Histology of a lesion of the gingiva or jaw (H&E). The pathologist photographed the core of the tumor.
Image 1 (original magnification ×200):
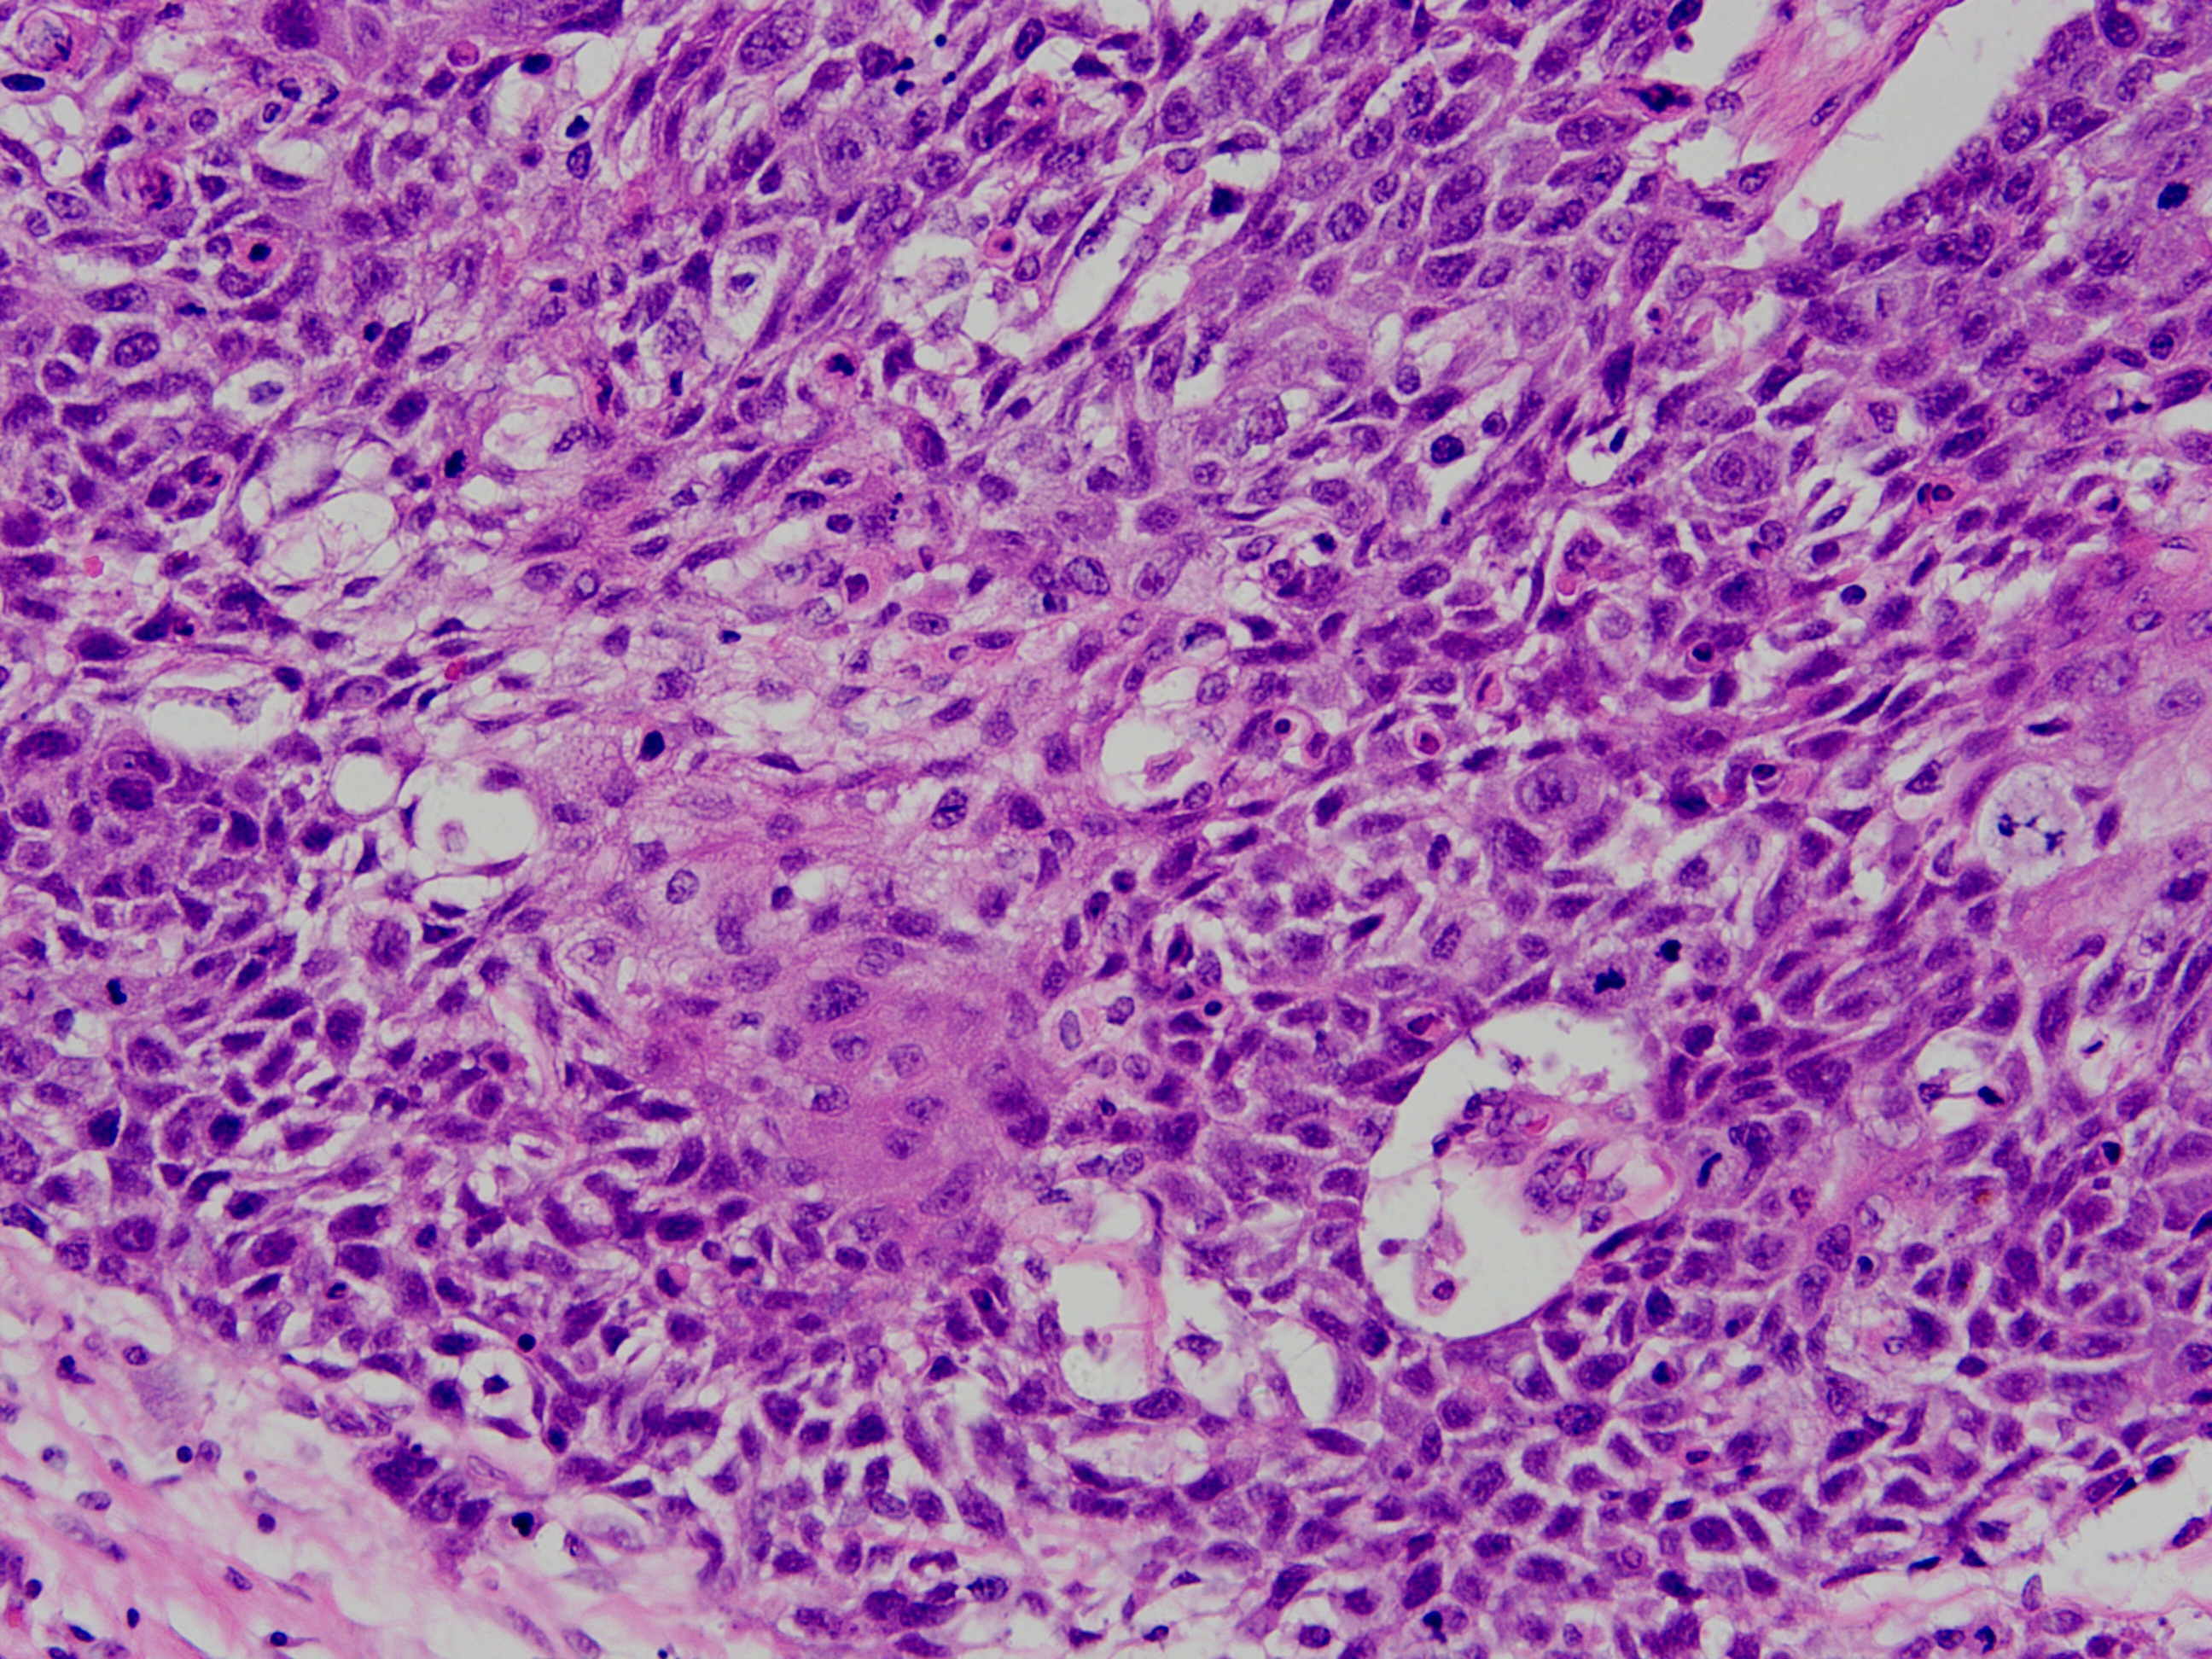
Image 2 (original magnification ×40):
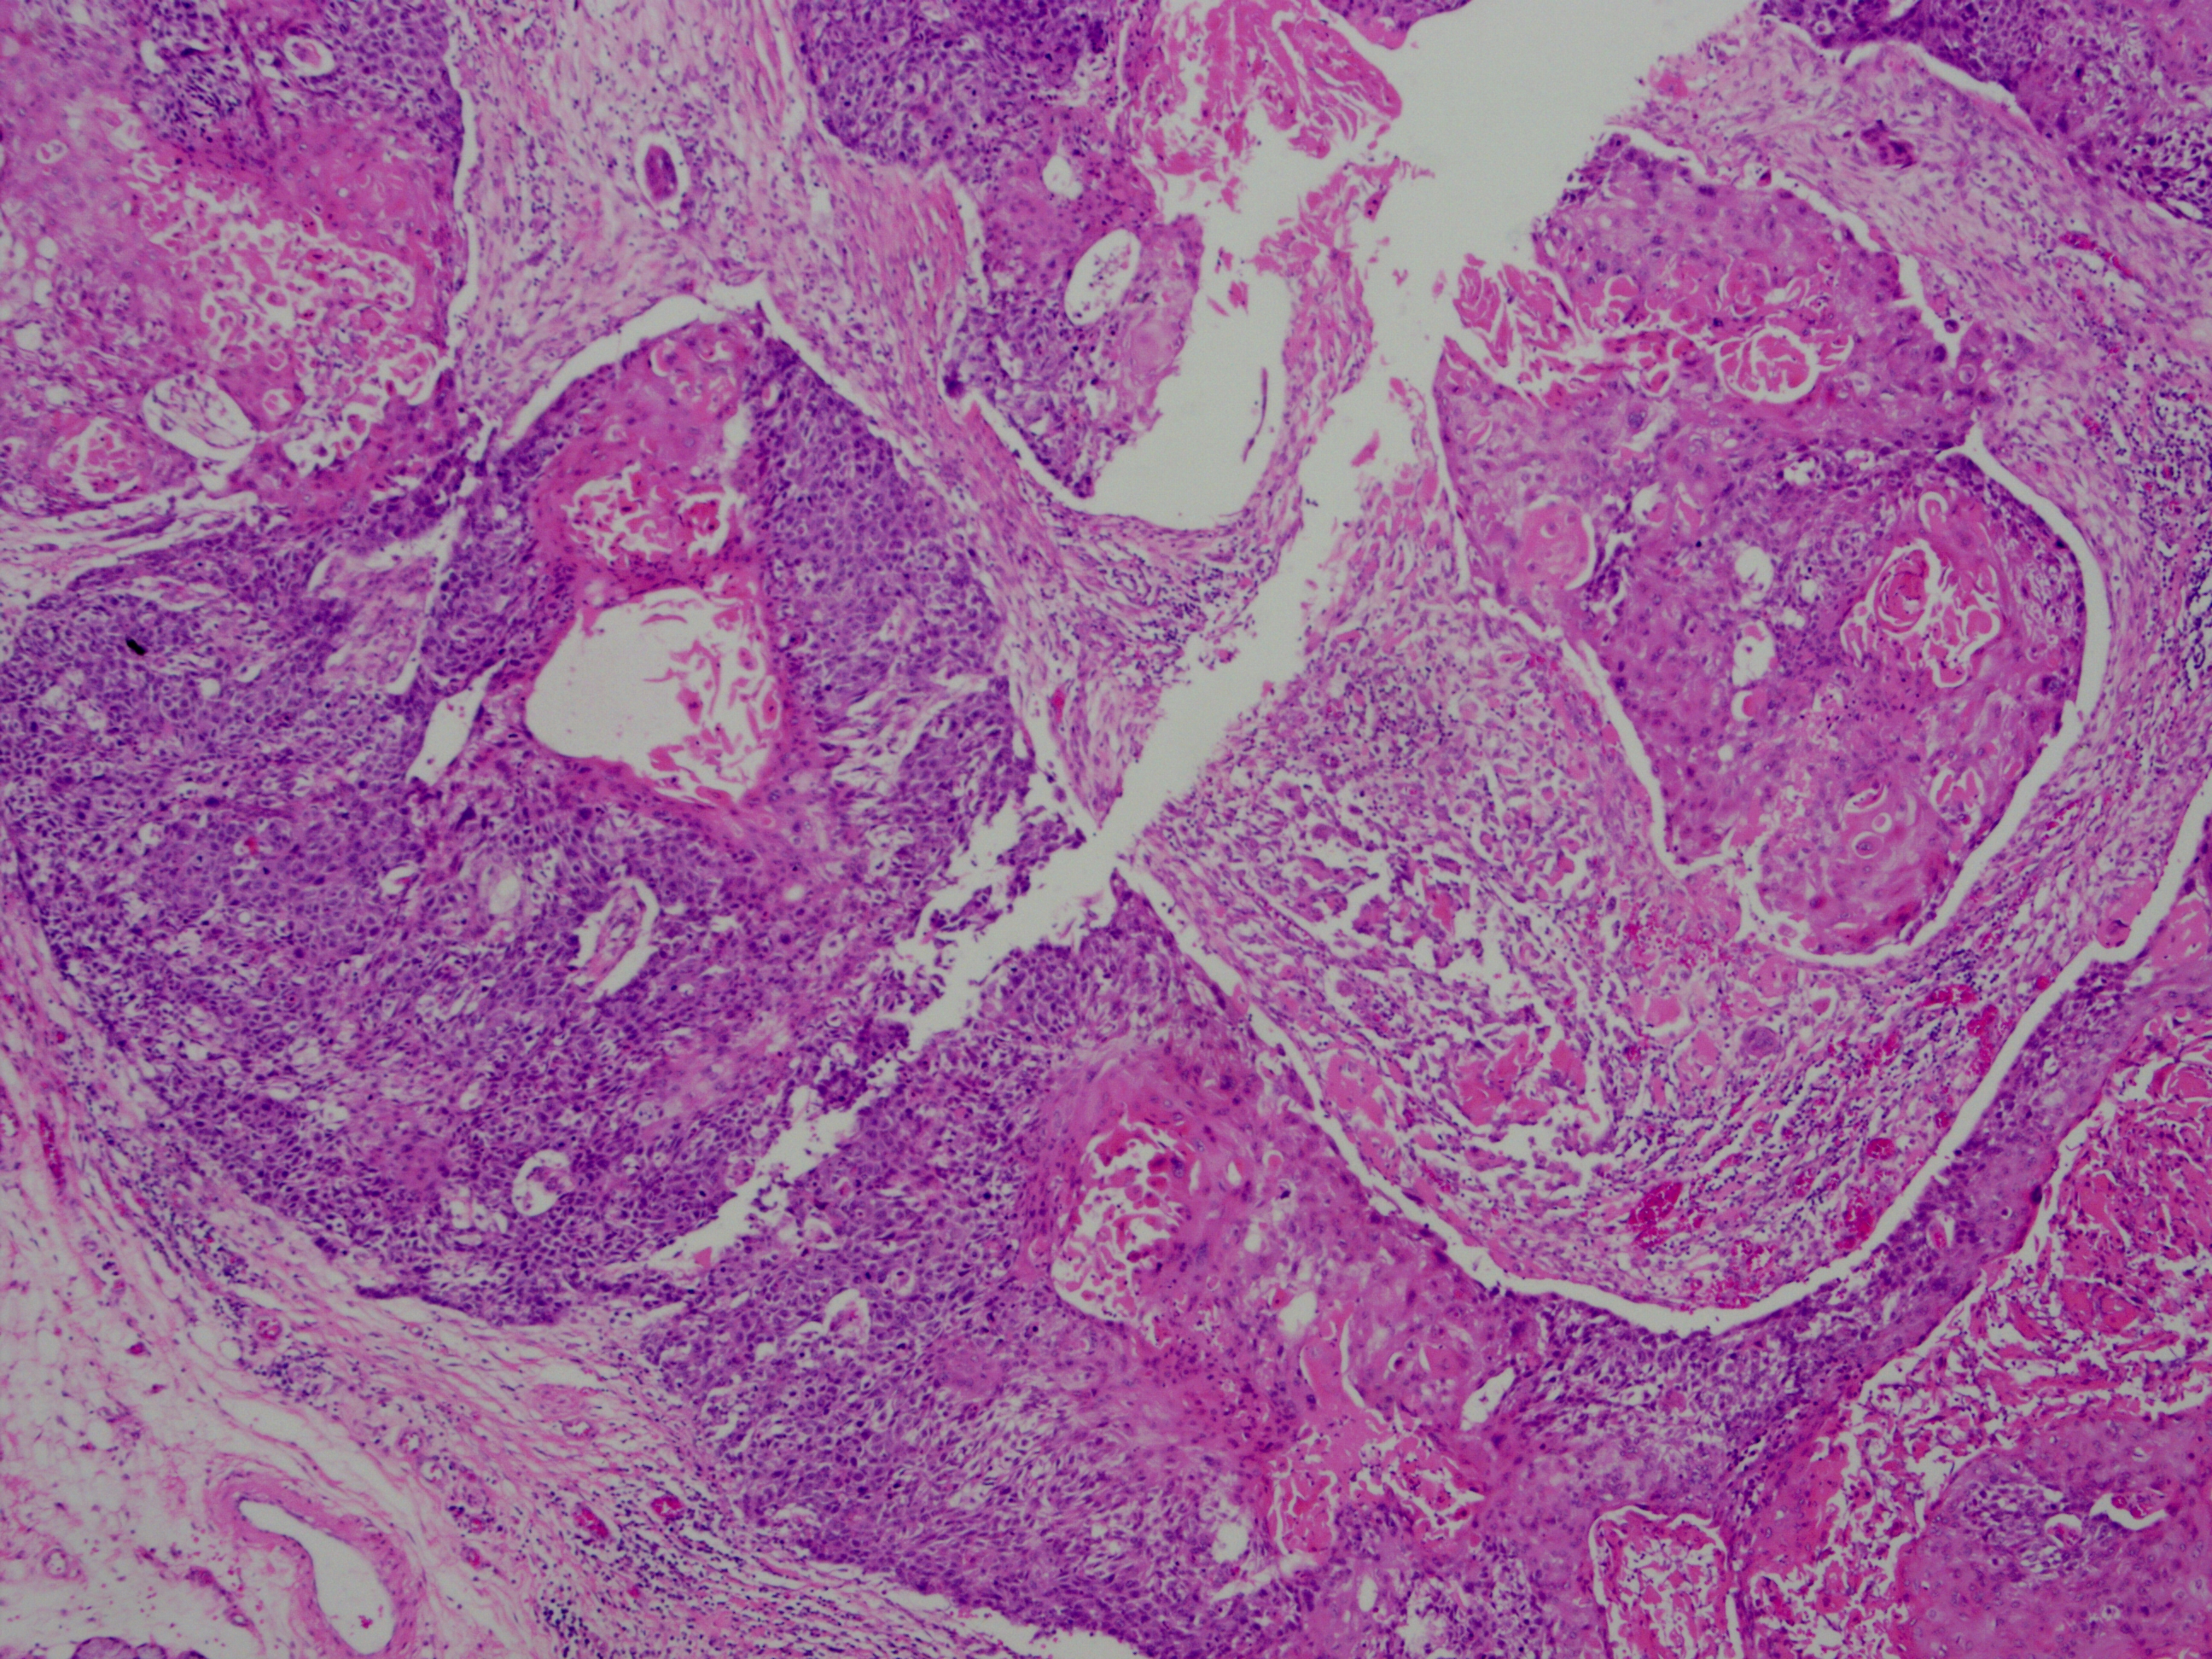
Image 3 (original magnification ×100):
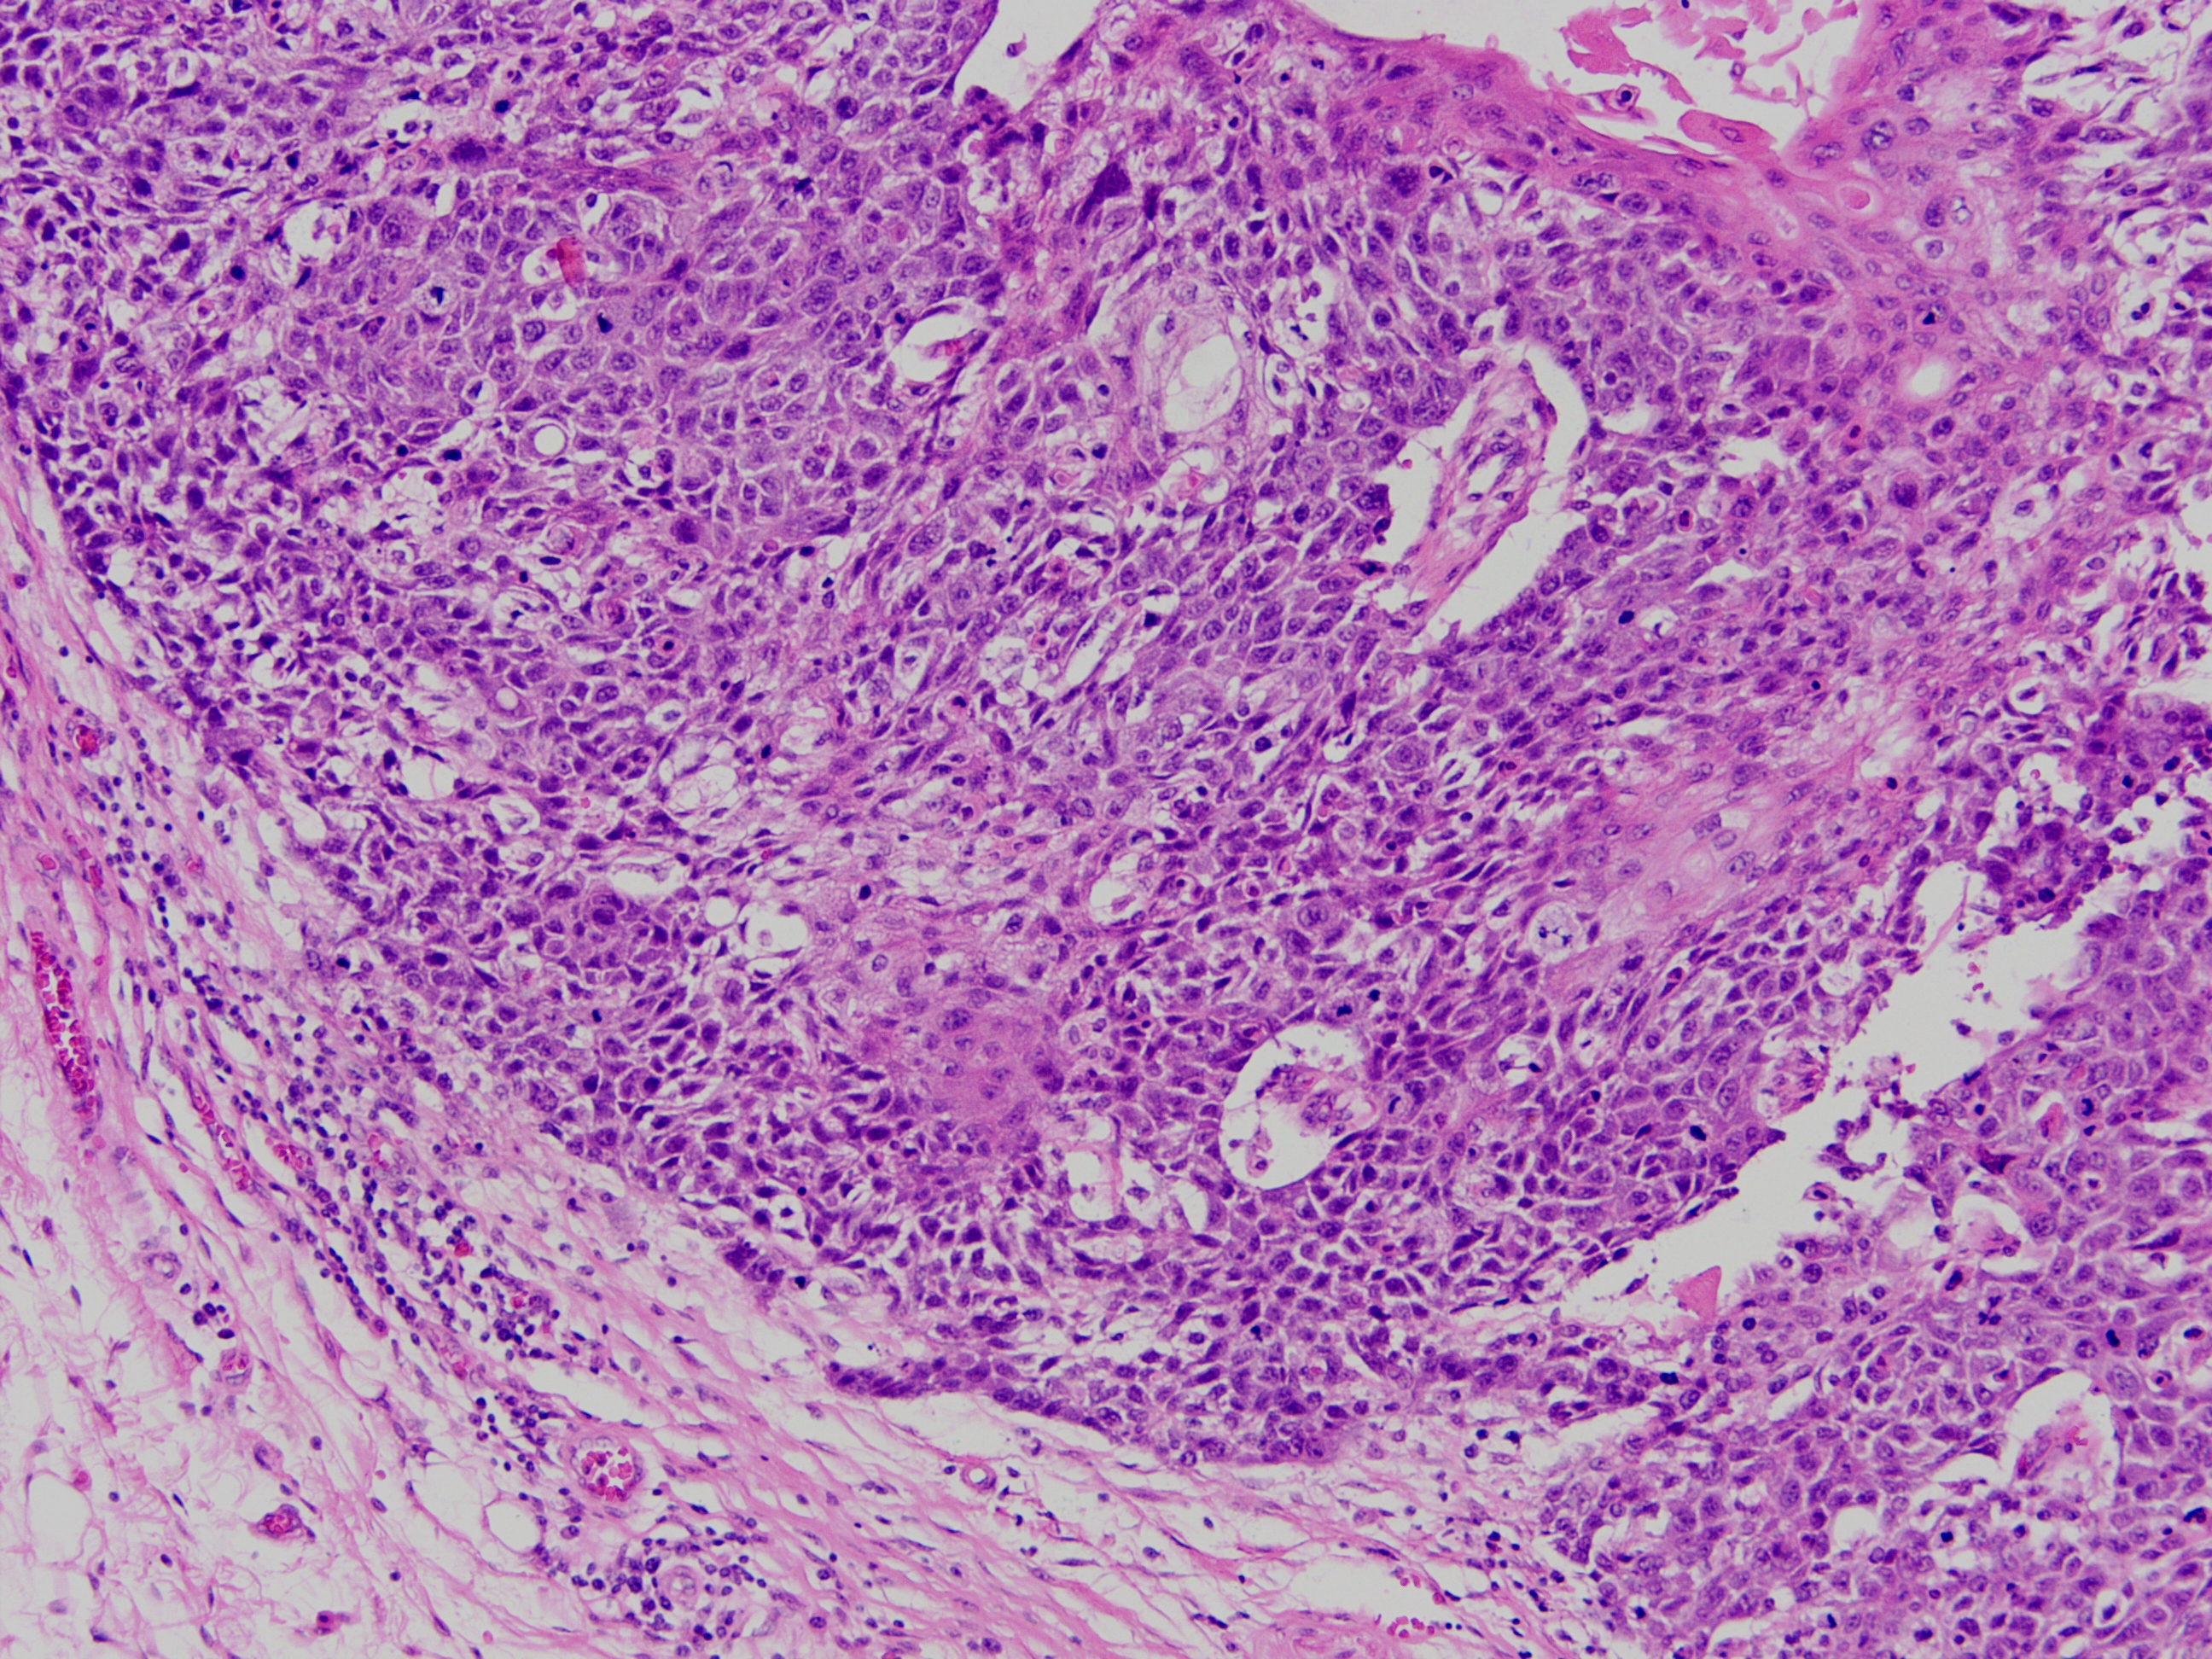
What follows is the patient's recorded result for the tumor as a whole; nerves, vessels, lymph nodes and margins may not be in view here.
The patient's tumor was reported as moderately differentiated squamous cell carcinoma of the gingiva or jaw. There is no record of perineural invasion (PNI), vascular invasion or metastasis to head and neck lymph nodes. The record gives the resection margin as clear of tumor.